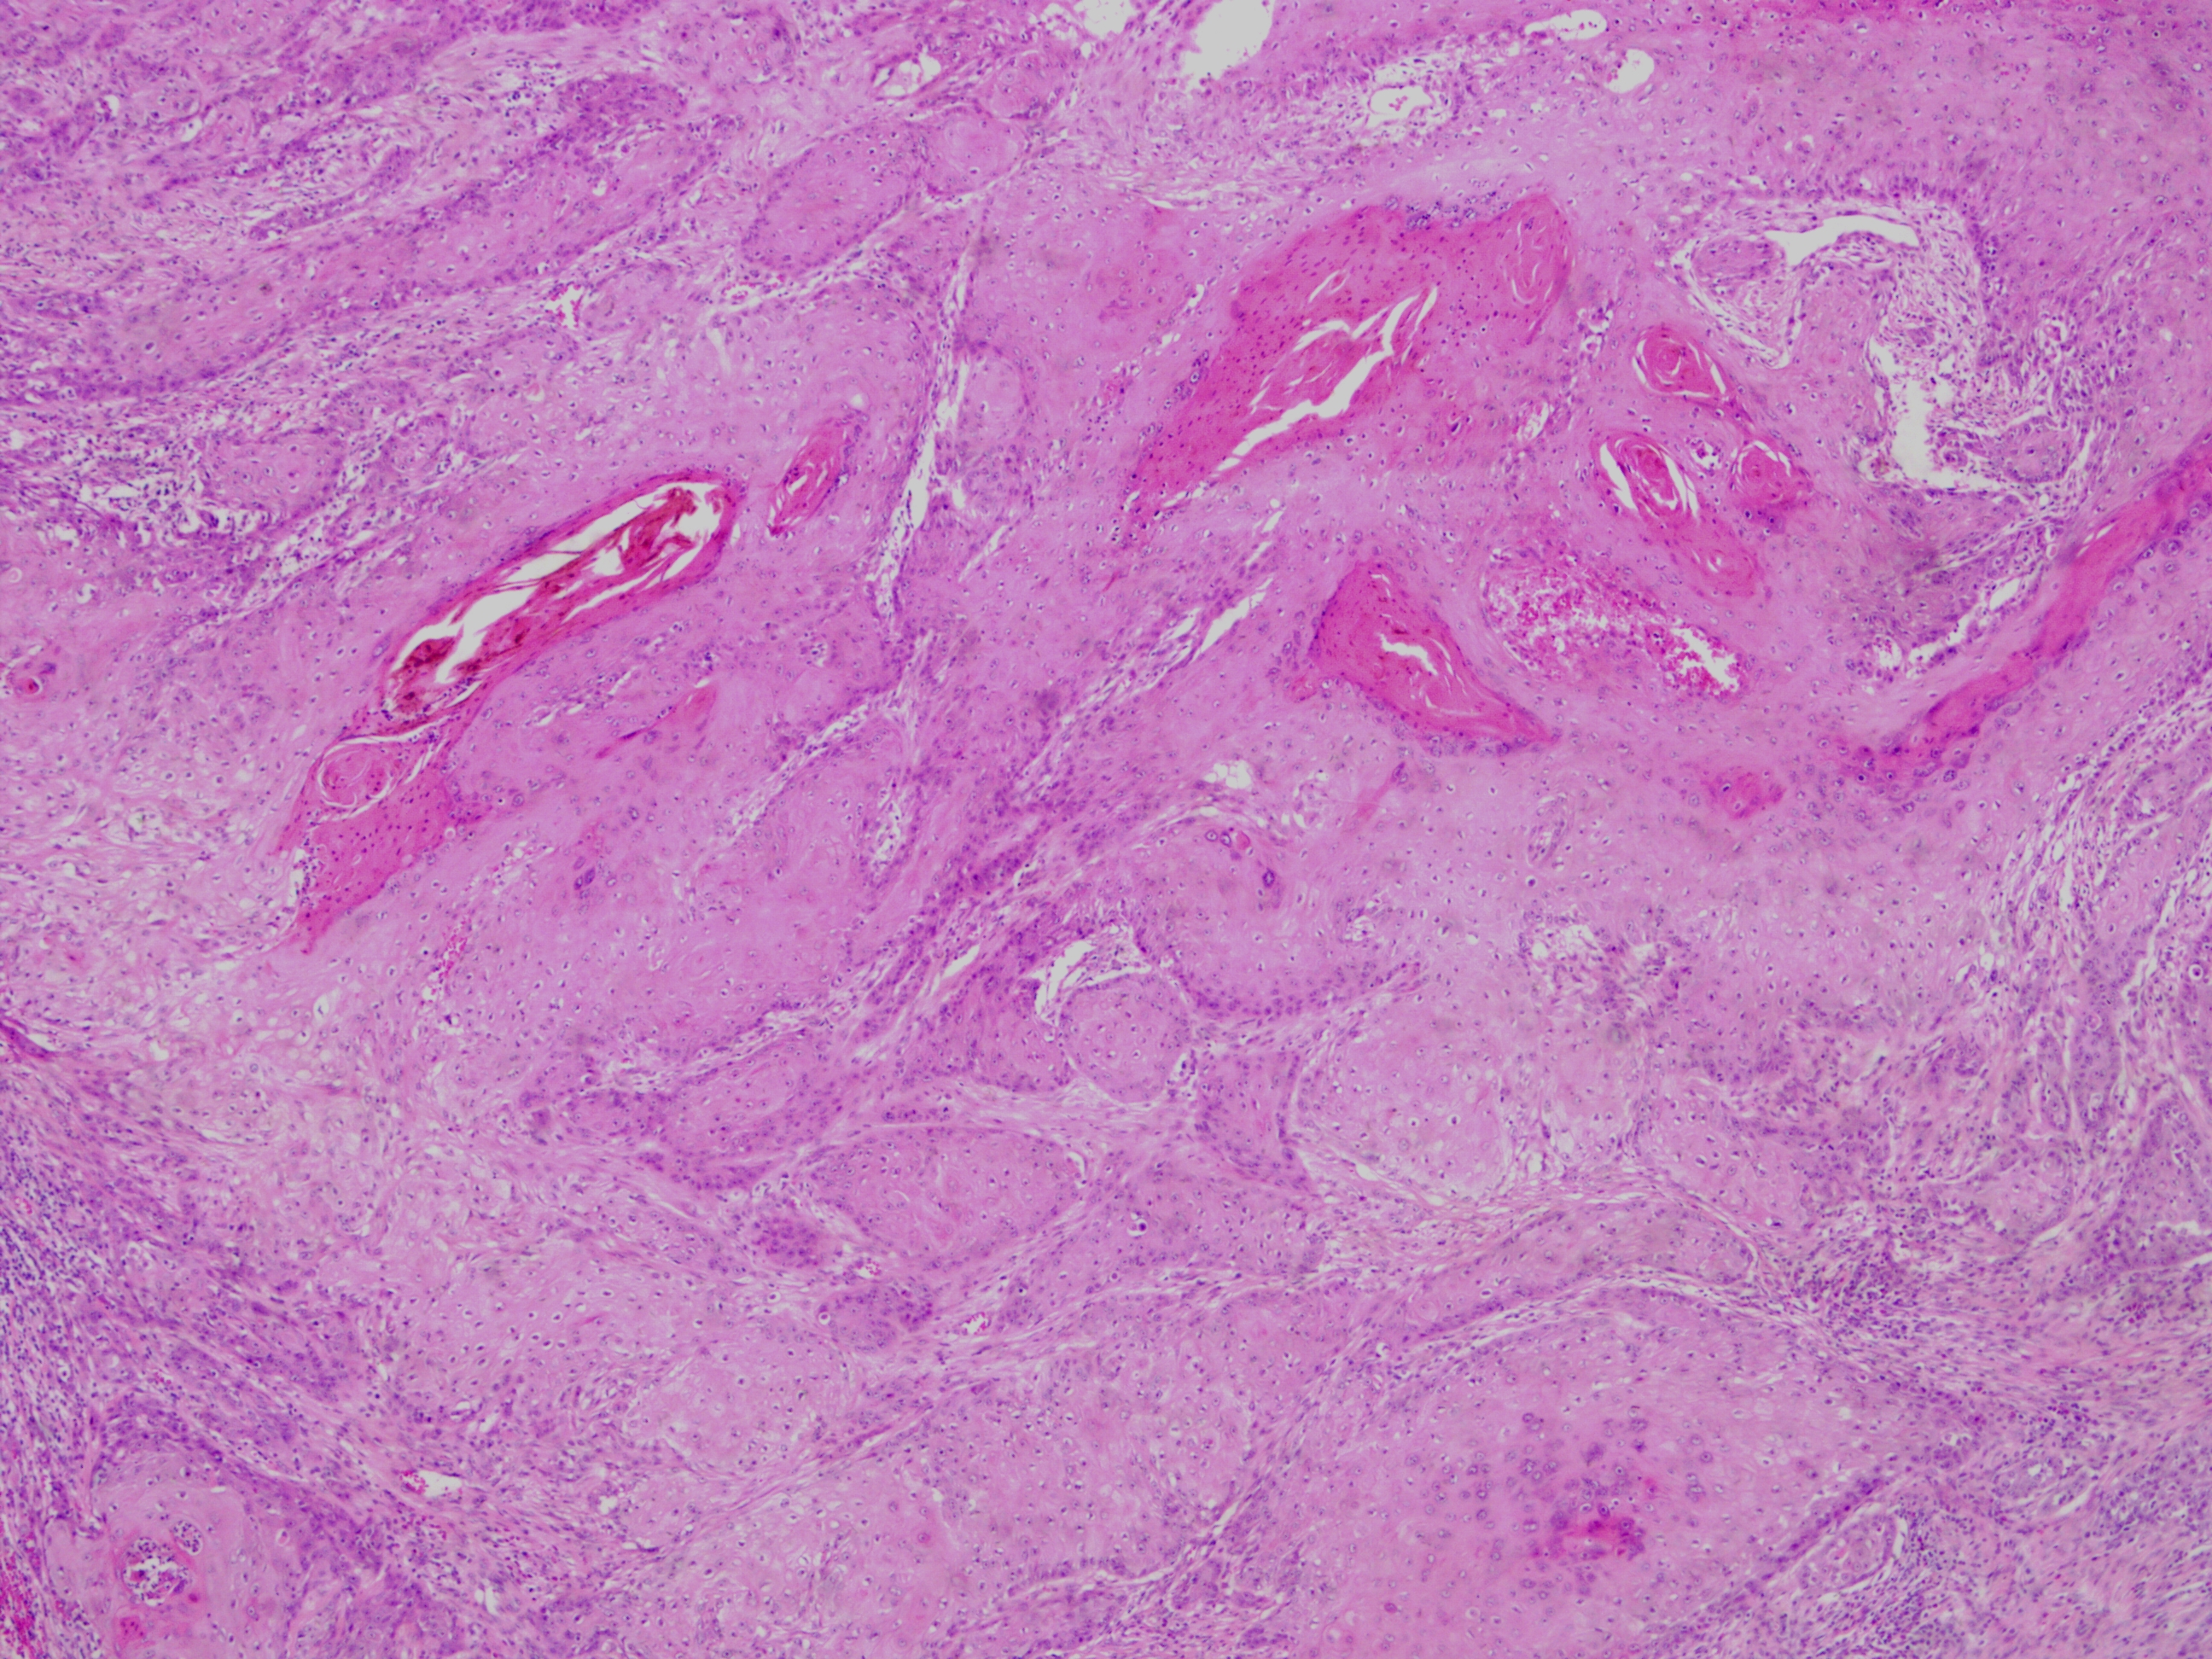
View 1: original magnification ×40.
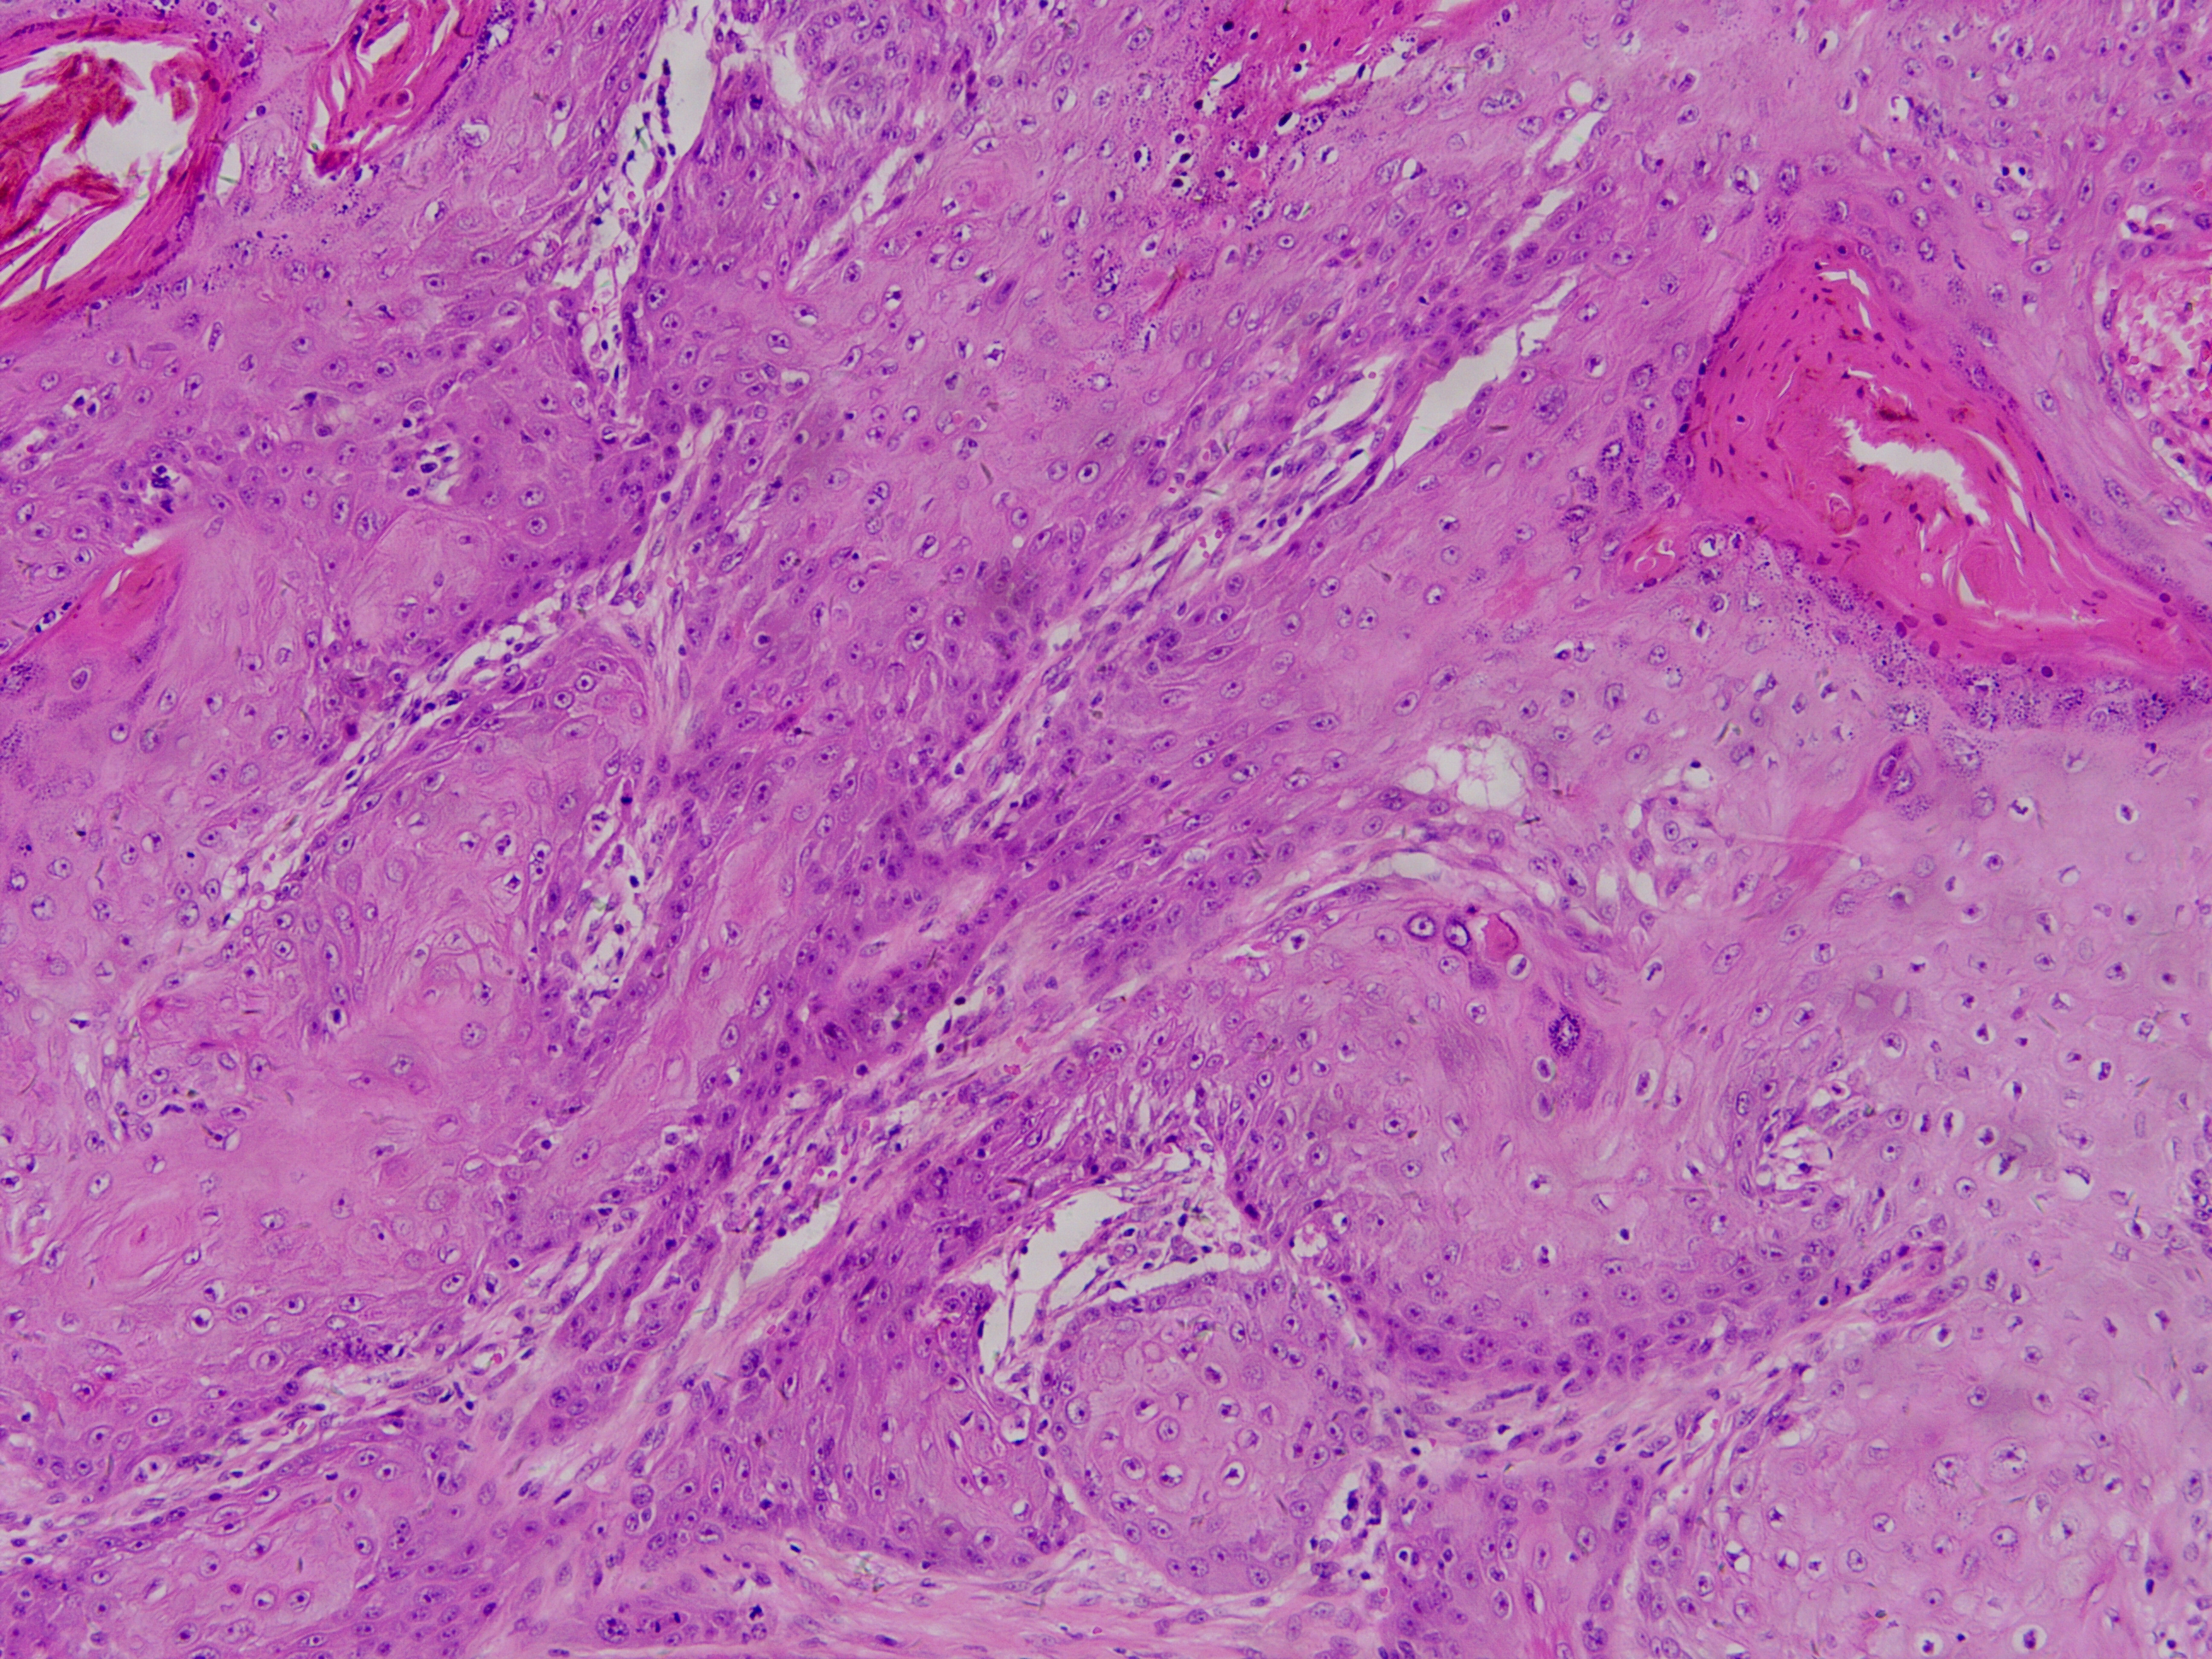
View 2: original magnification ×100.
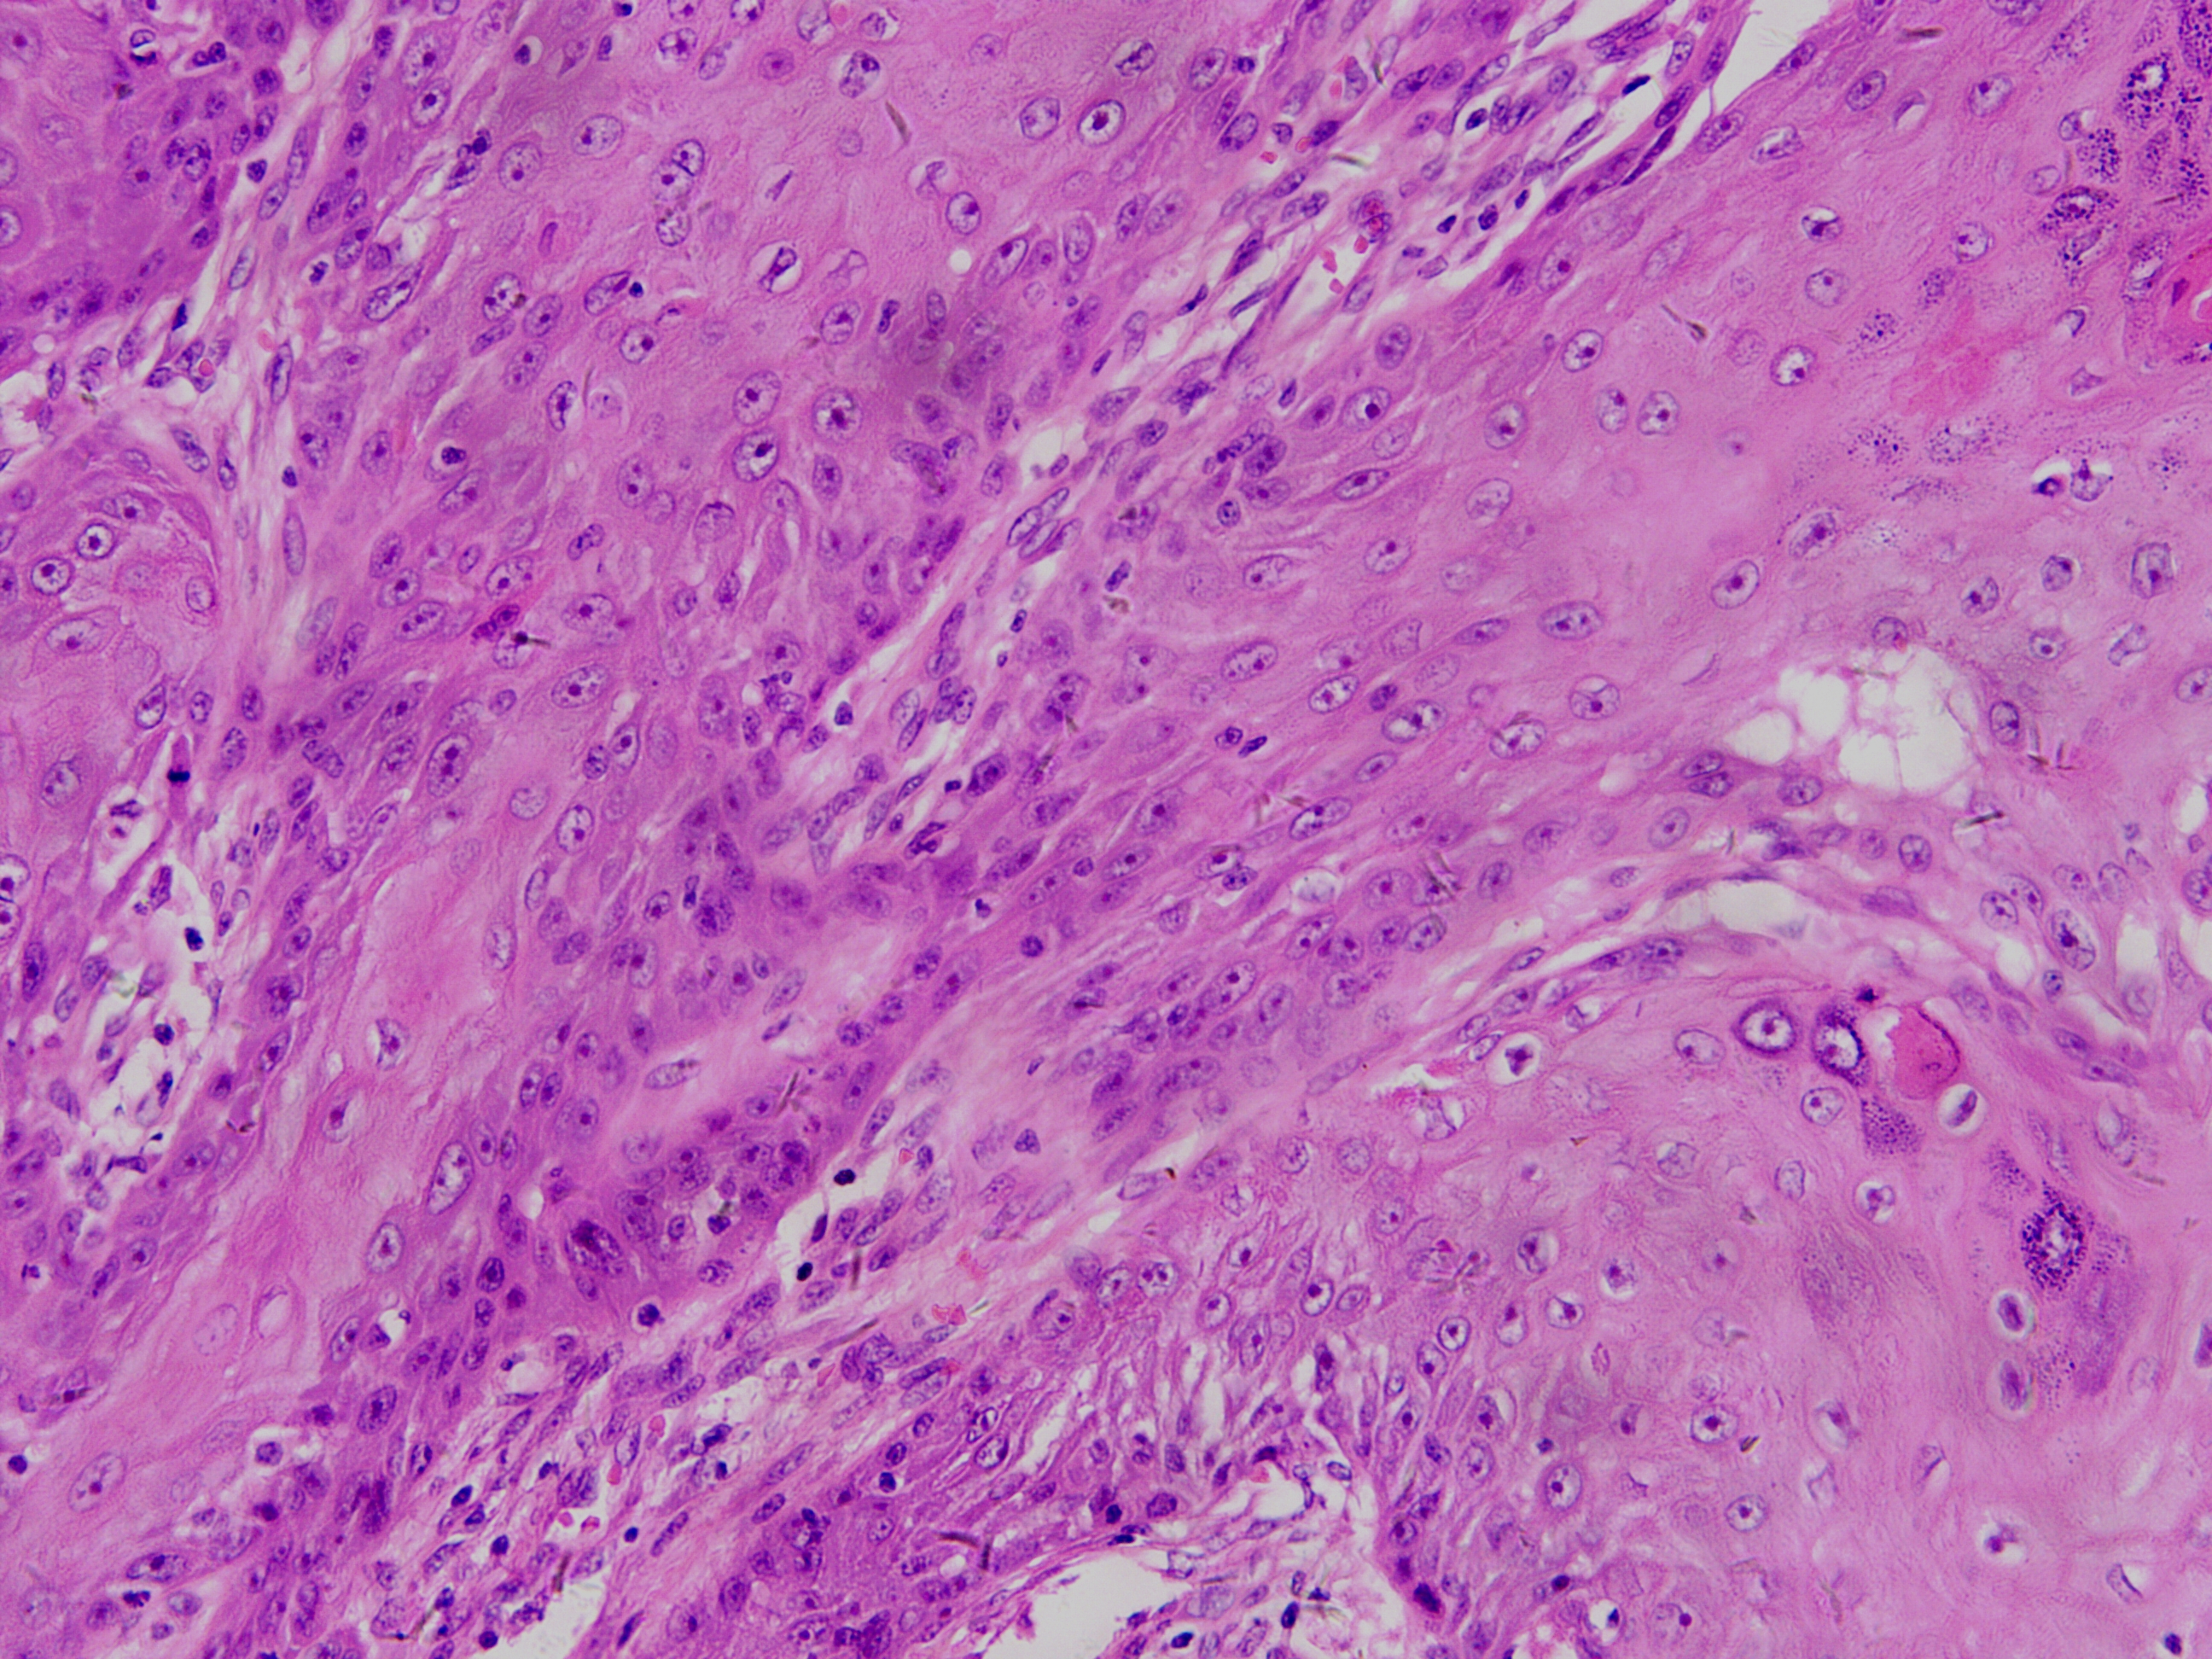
View 3: original magnification ×200.
Paraffin section from the gingiva or jaw, H&E: three microscope photos from the core of the tumor.
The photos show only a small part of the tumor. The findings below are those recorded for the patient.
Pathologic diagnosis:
Oral squamous cell carcinoma, well differentiated.
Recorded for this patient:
The patient's record lists metastasis to head and neck lymph nodes. There is no record of intravascular tumor emboli or perineural invasion. The record gives the surgical margin as negative.